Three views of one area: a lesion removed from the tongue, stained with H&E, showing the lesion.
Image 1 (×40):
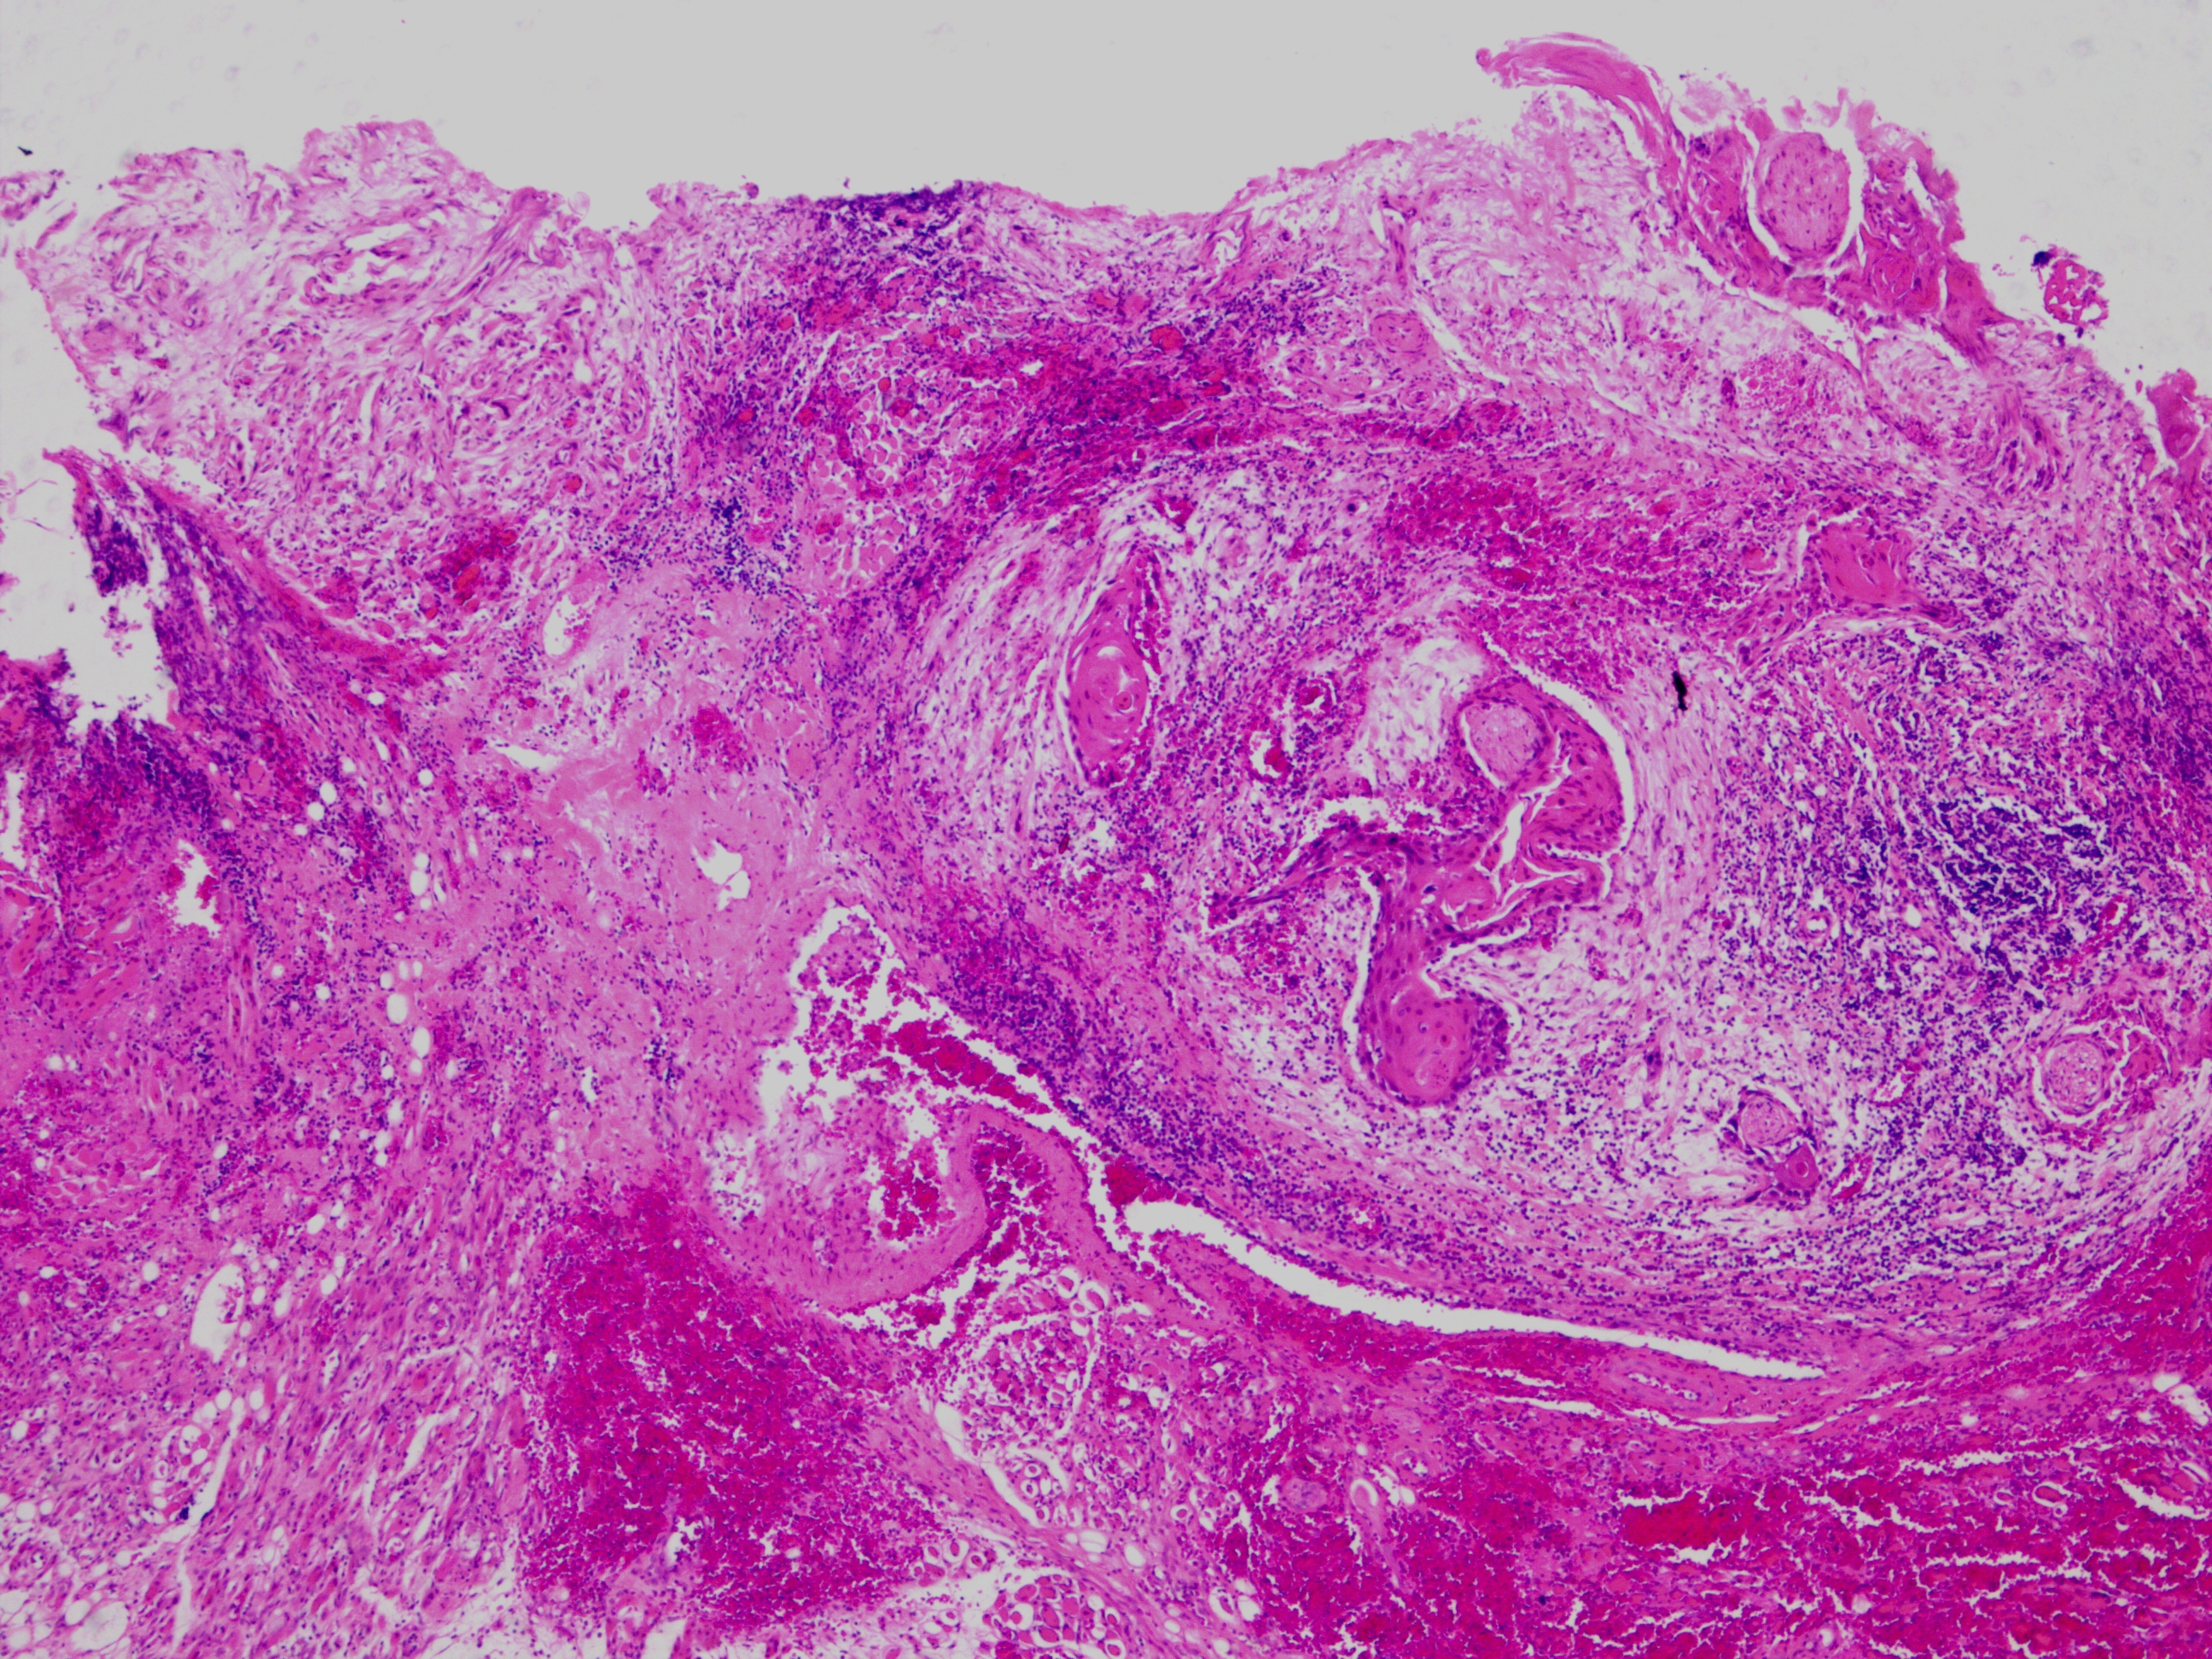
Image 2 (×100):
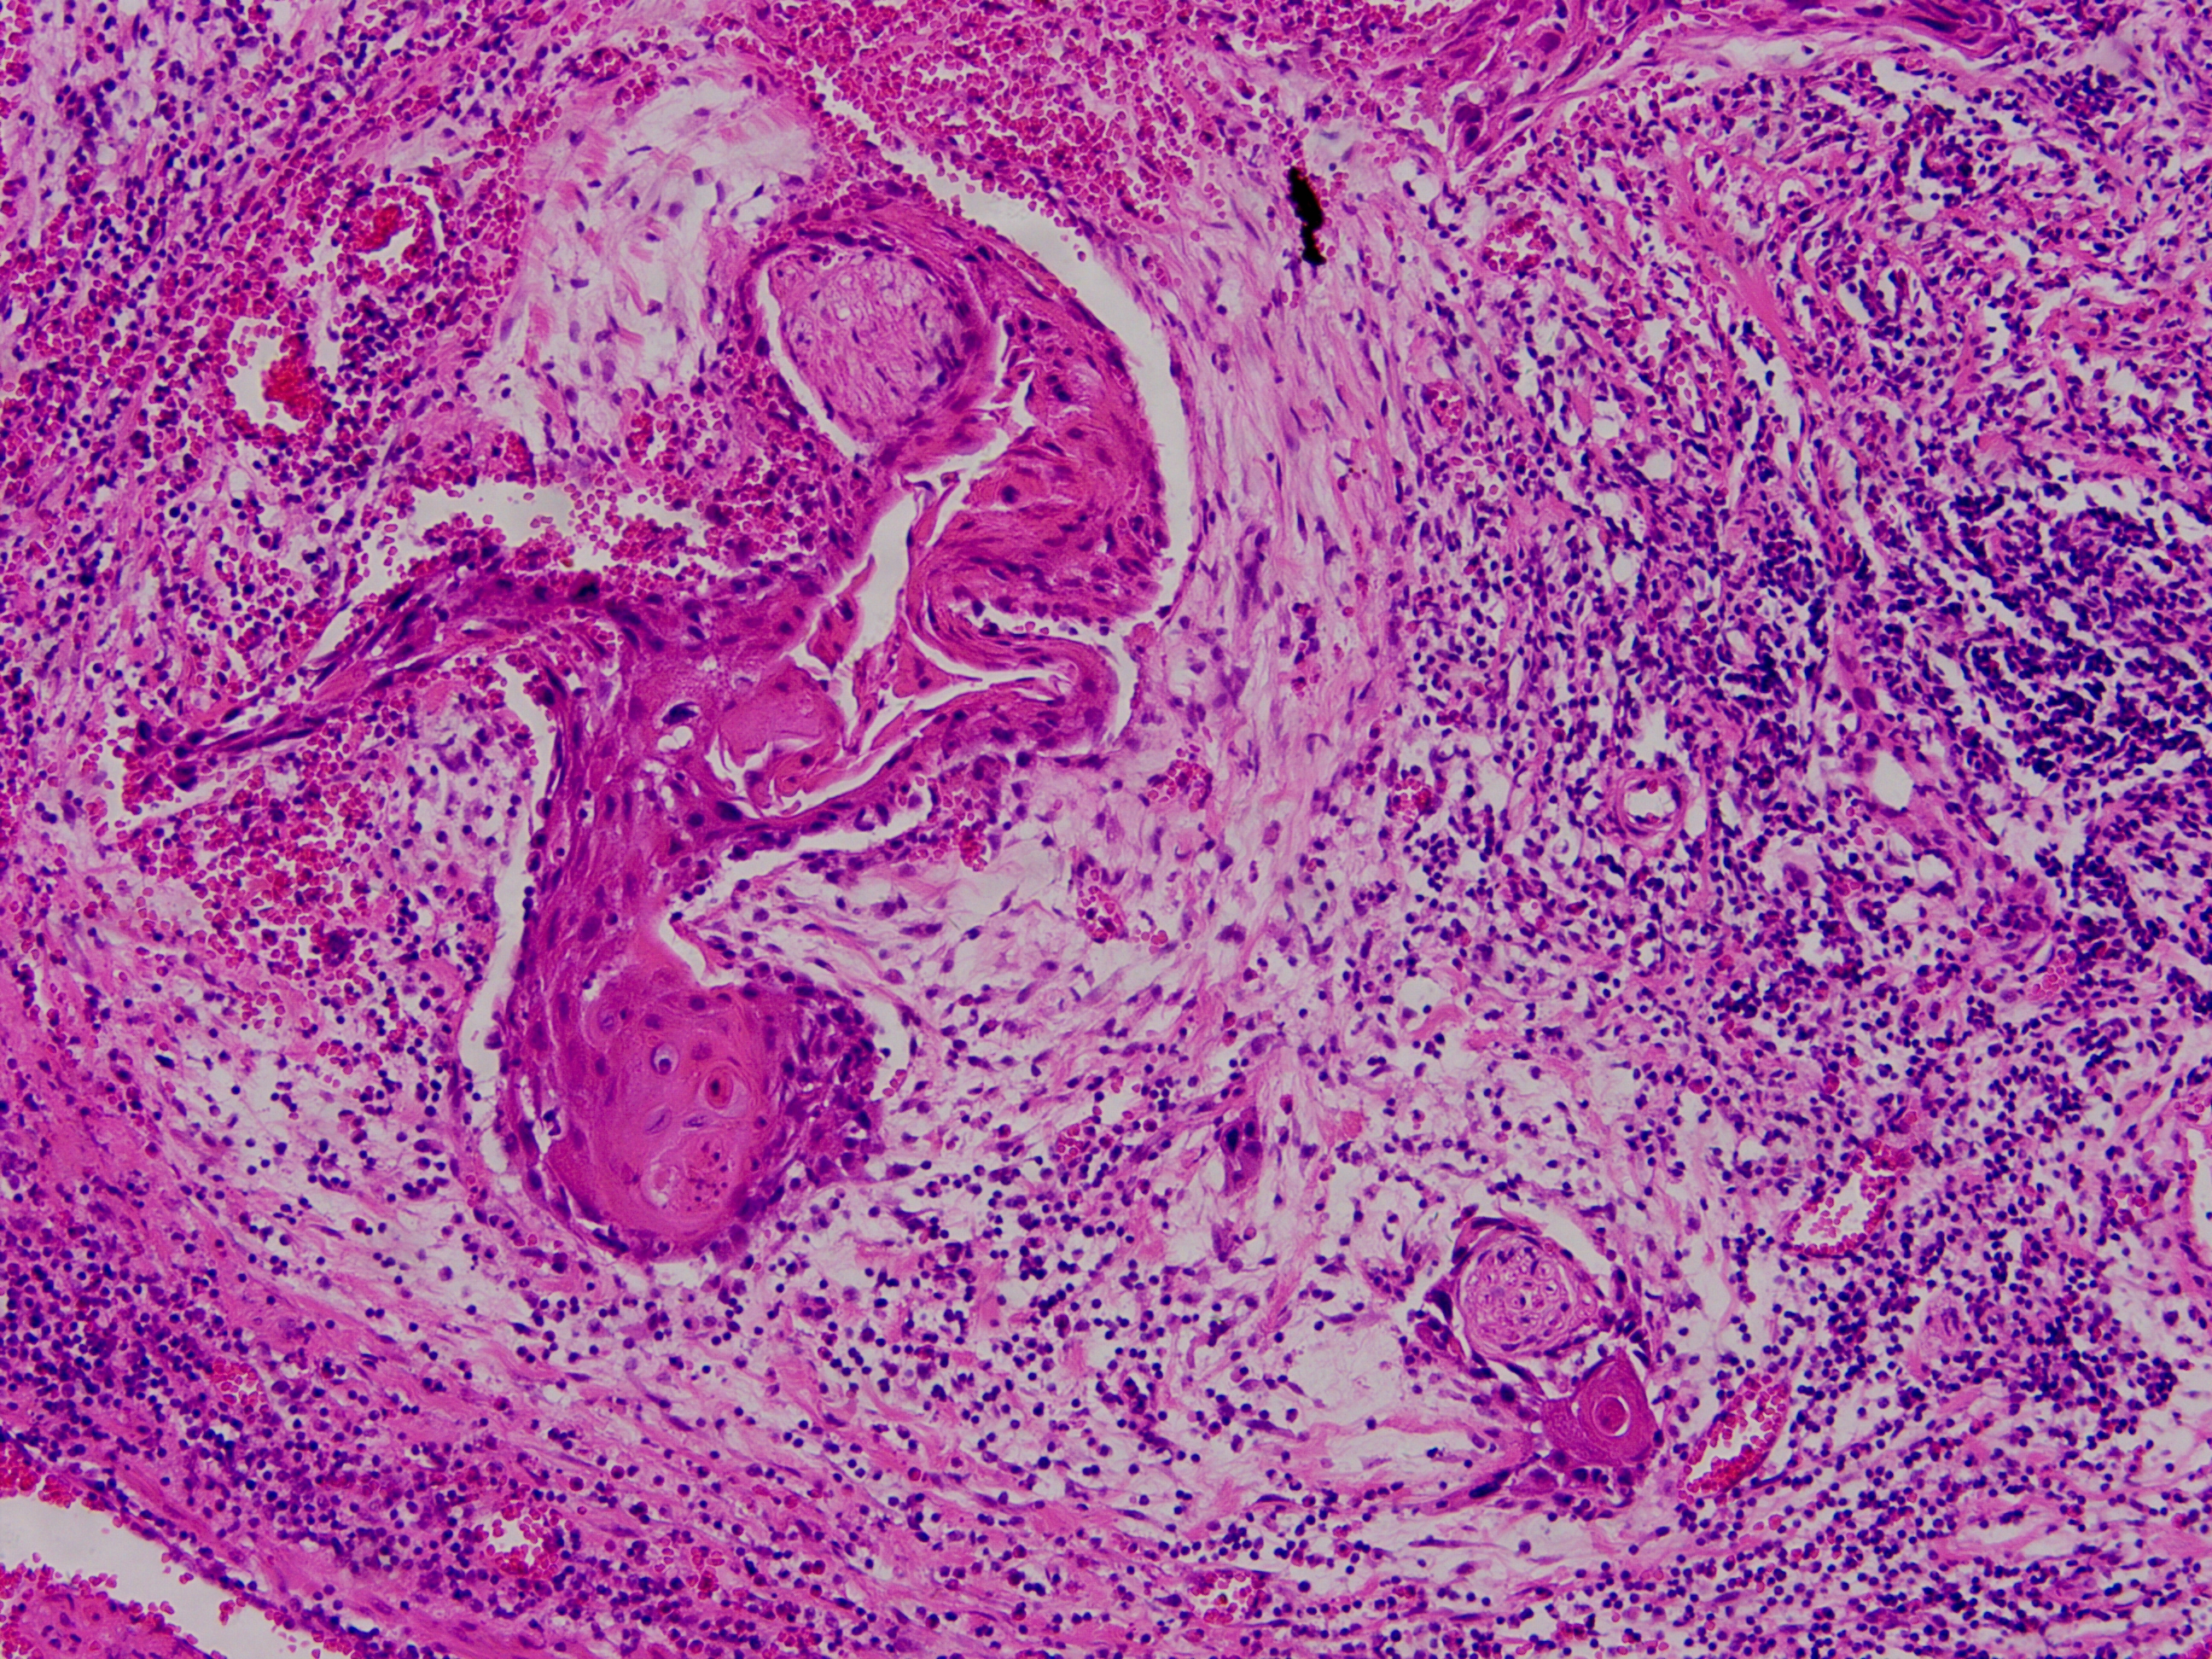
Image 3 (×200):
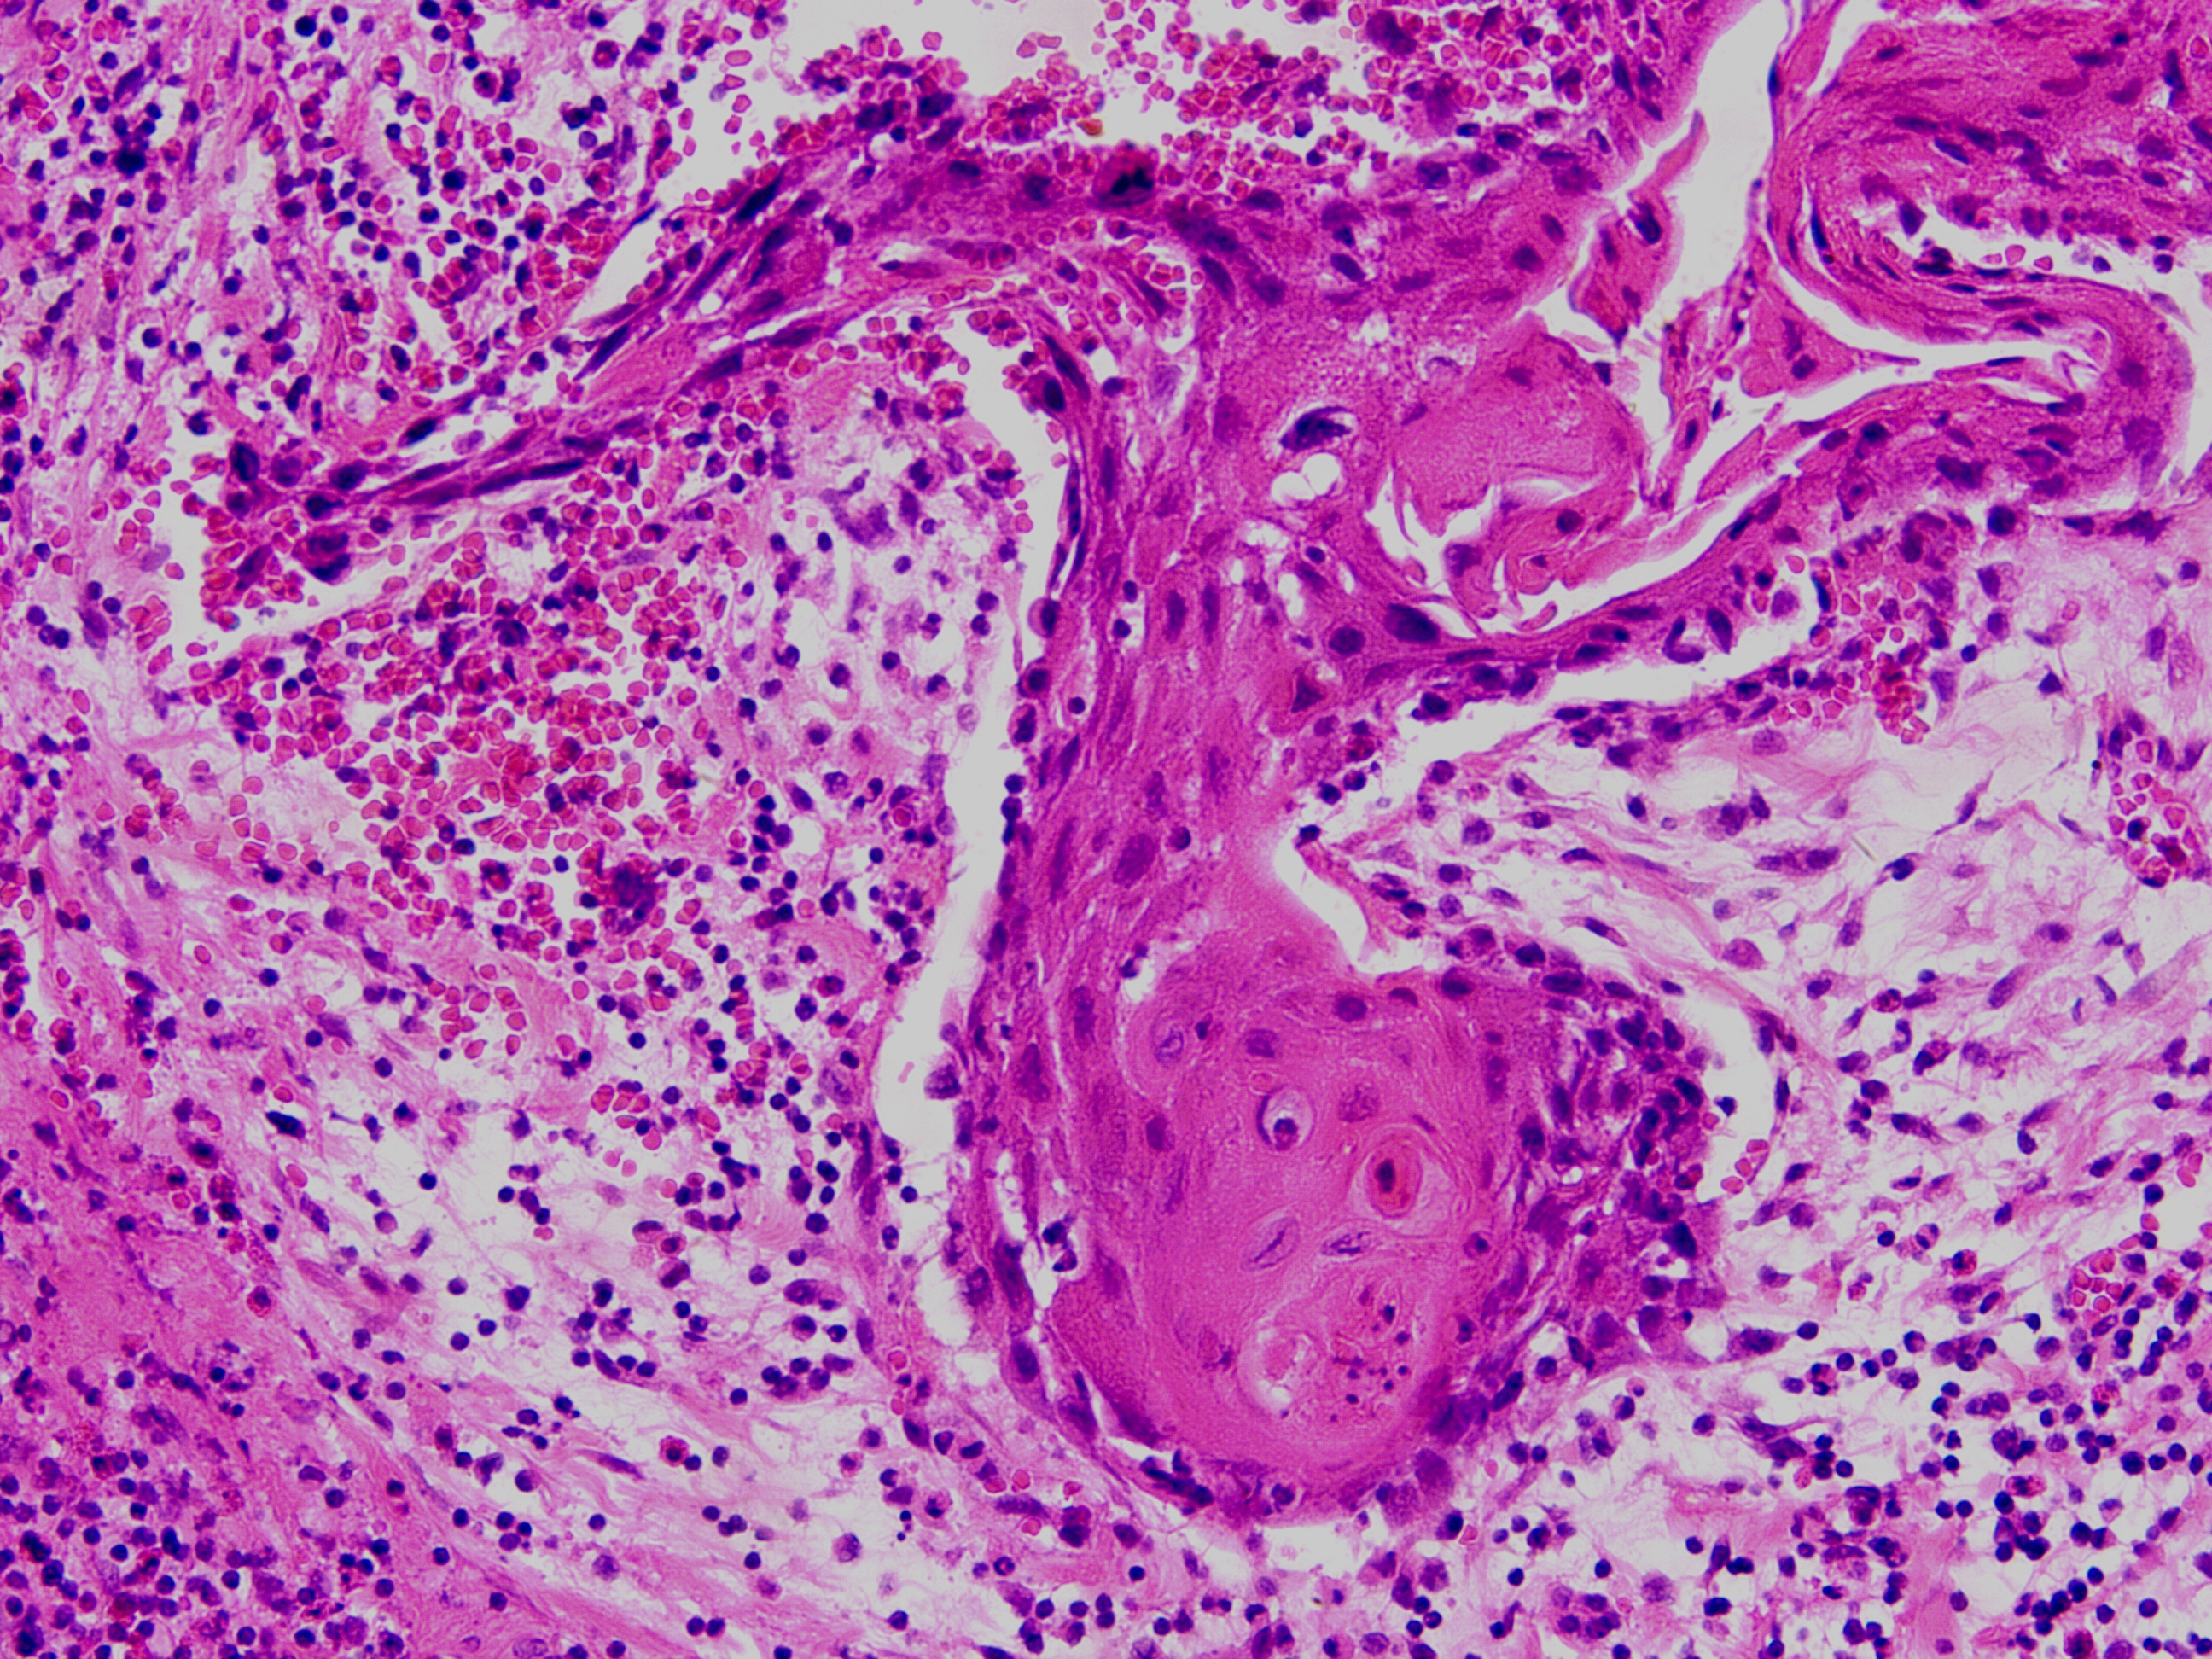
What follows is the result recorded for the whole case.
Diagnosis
Moderately differentiated oral squamous cell carcinoma.